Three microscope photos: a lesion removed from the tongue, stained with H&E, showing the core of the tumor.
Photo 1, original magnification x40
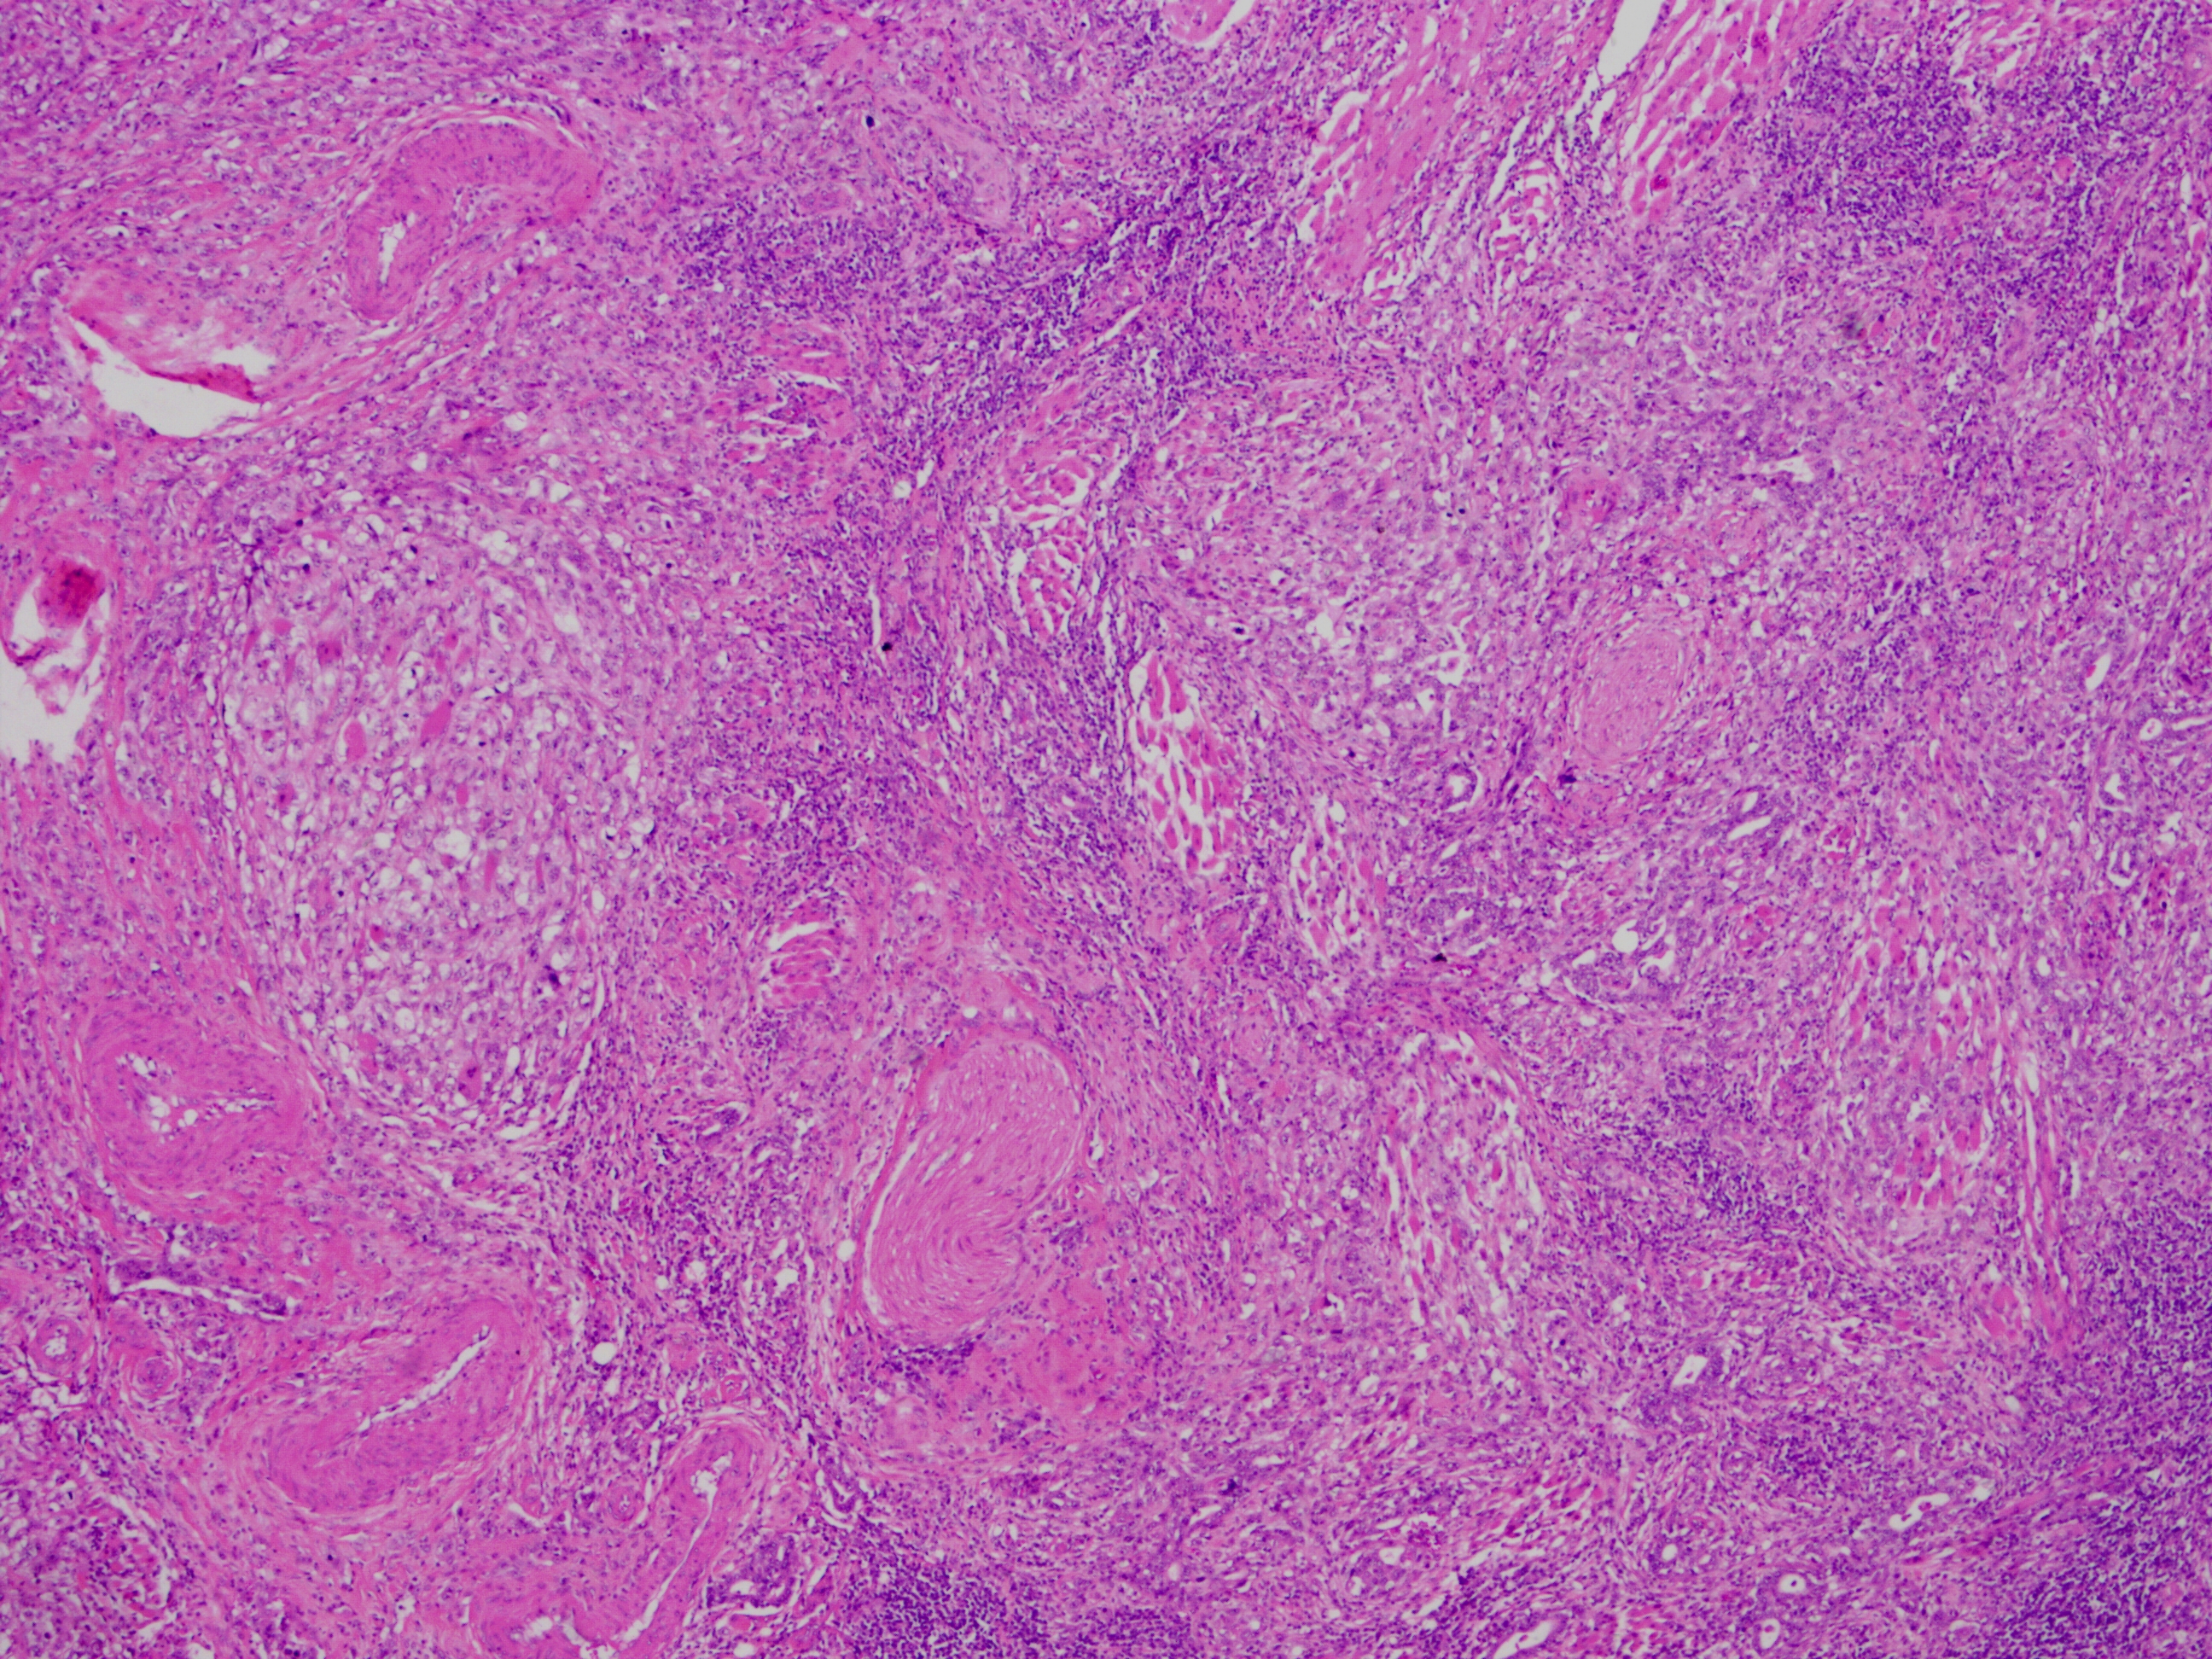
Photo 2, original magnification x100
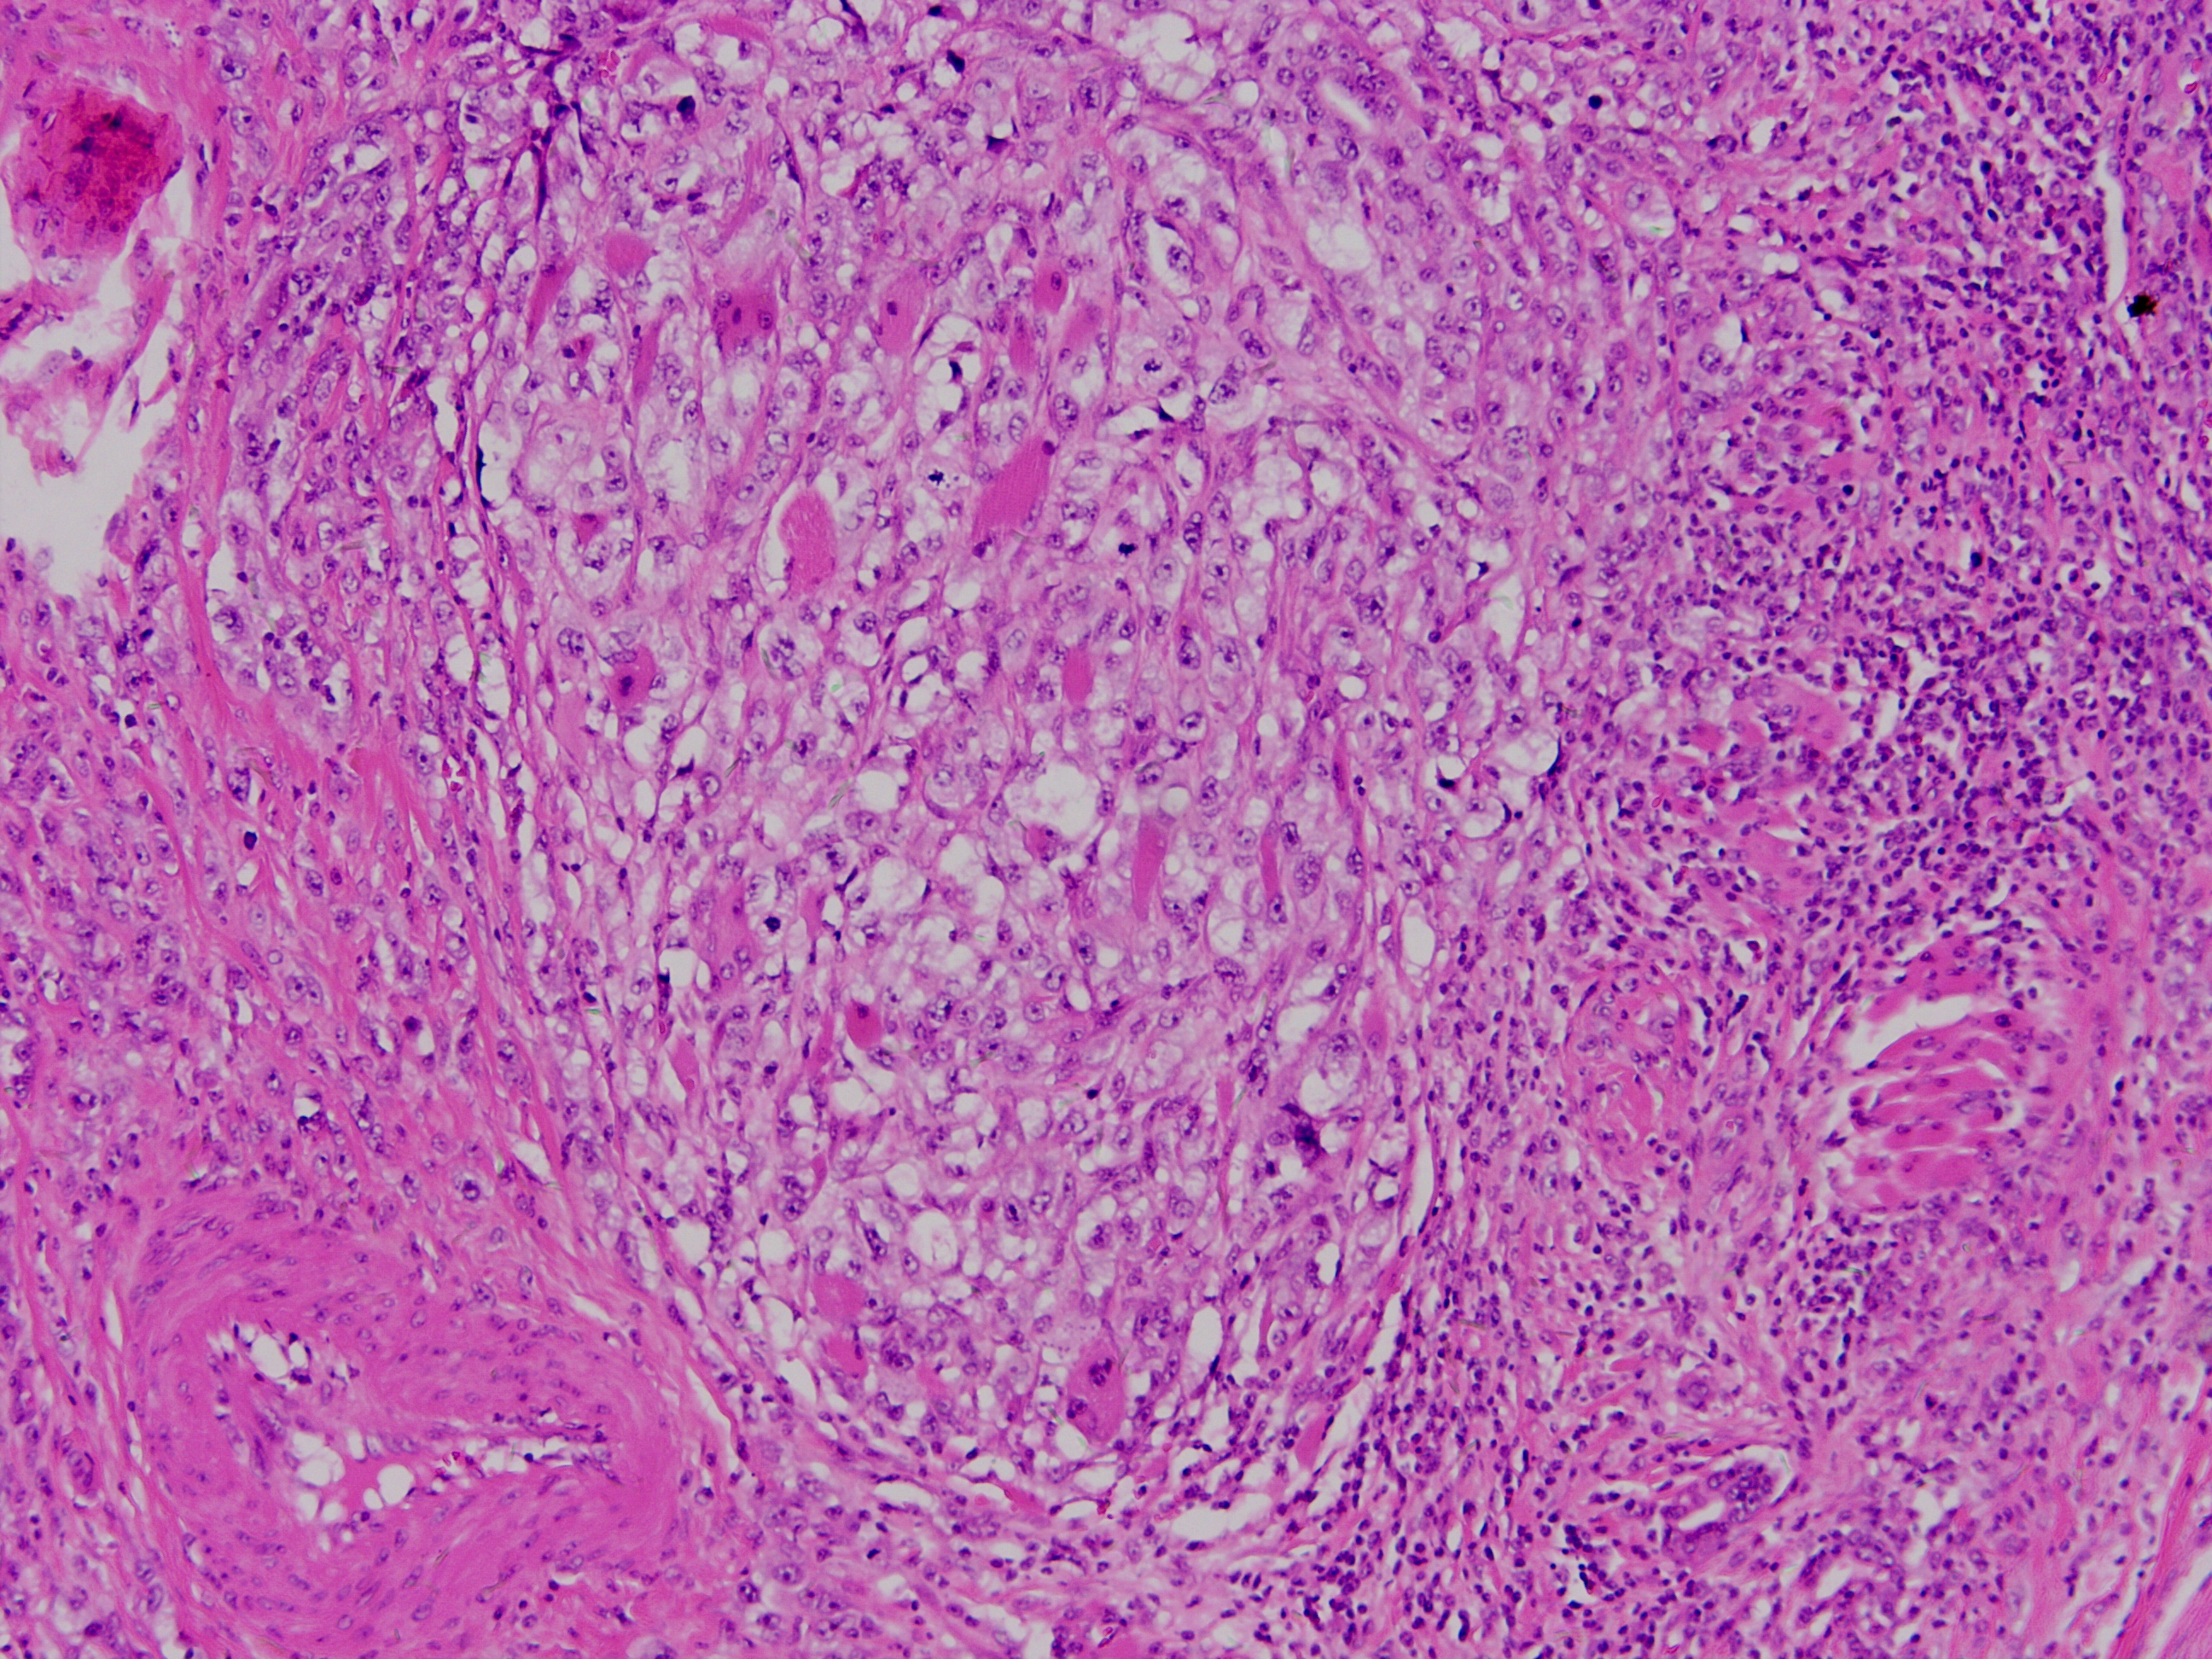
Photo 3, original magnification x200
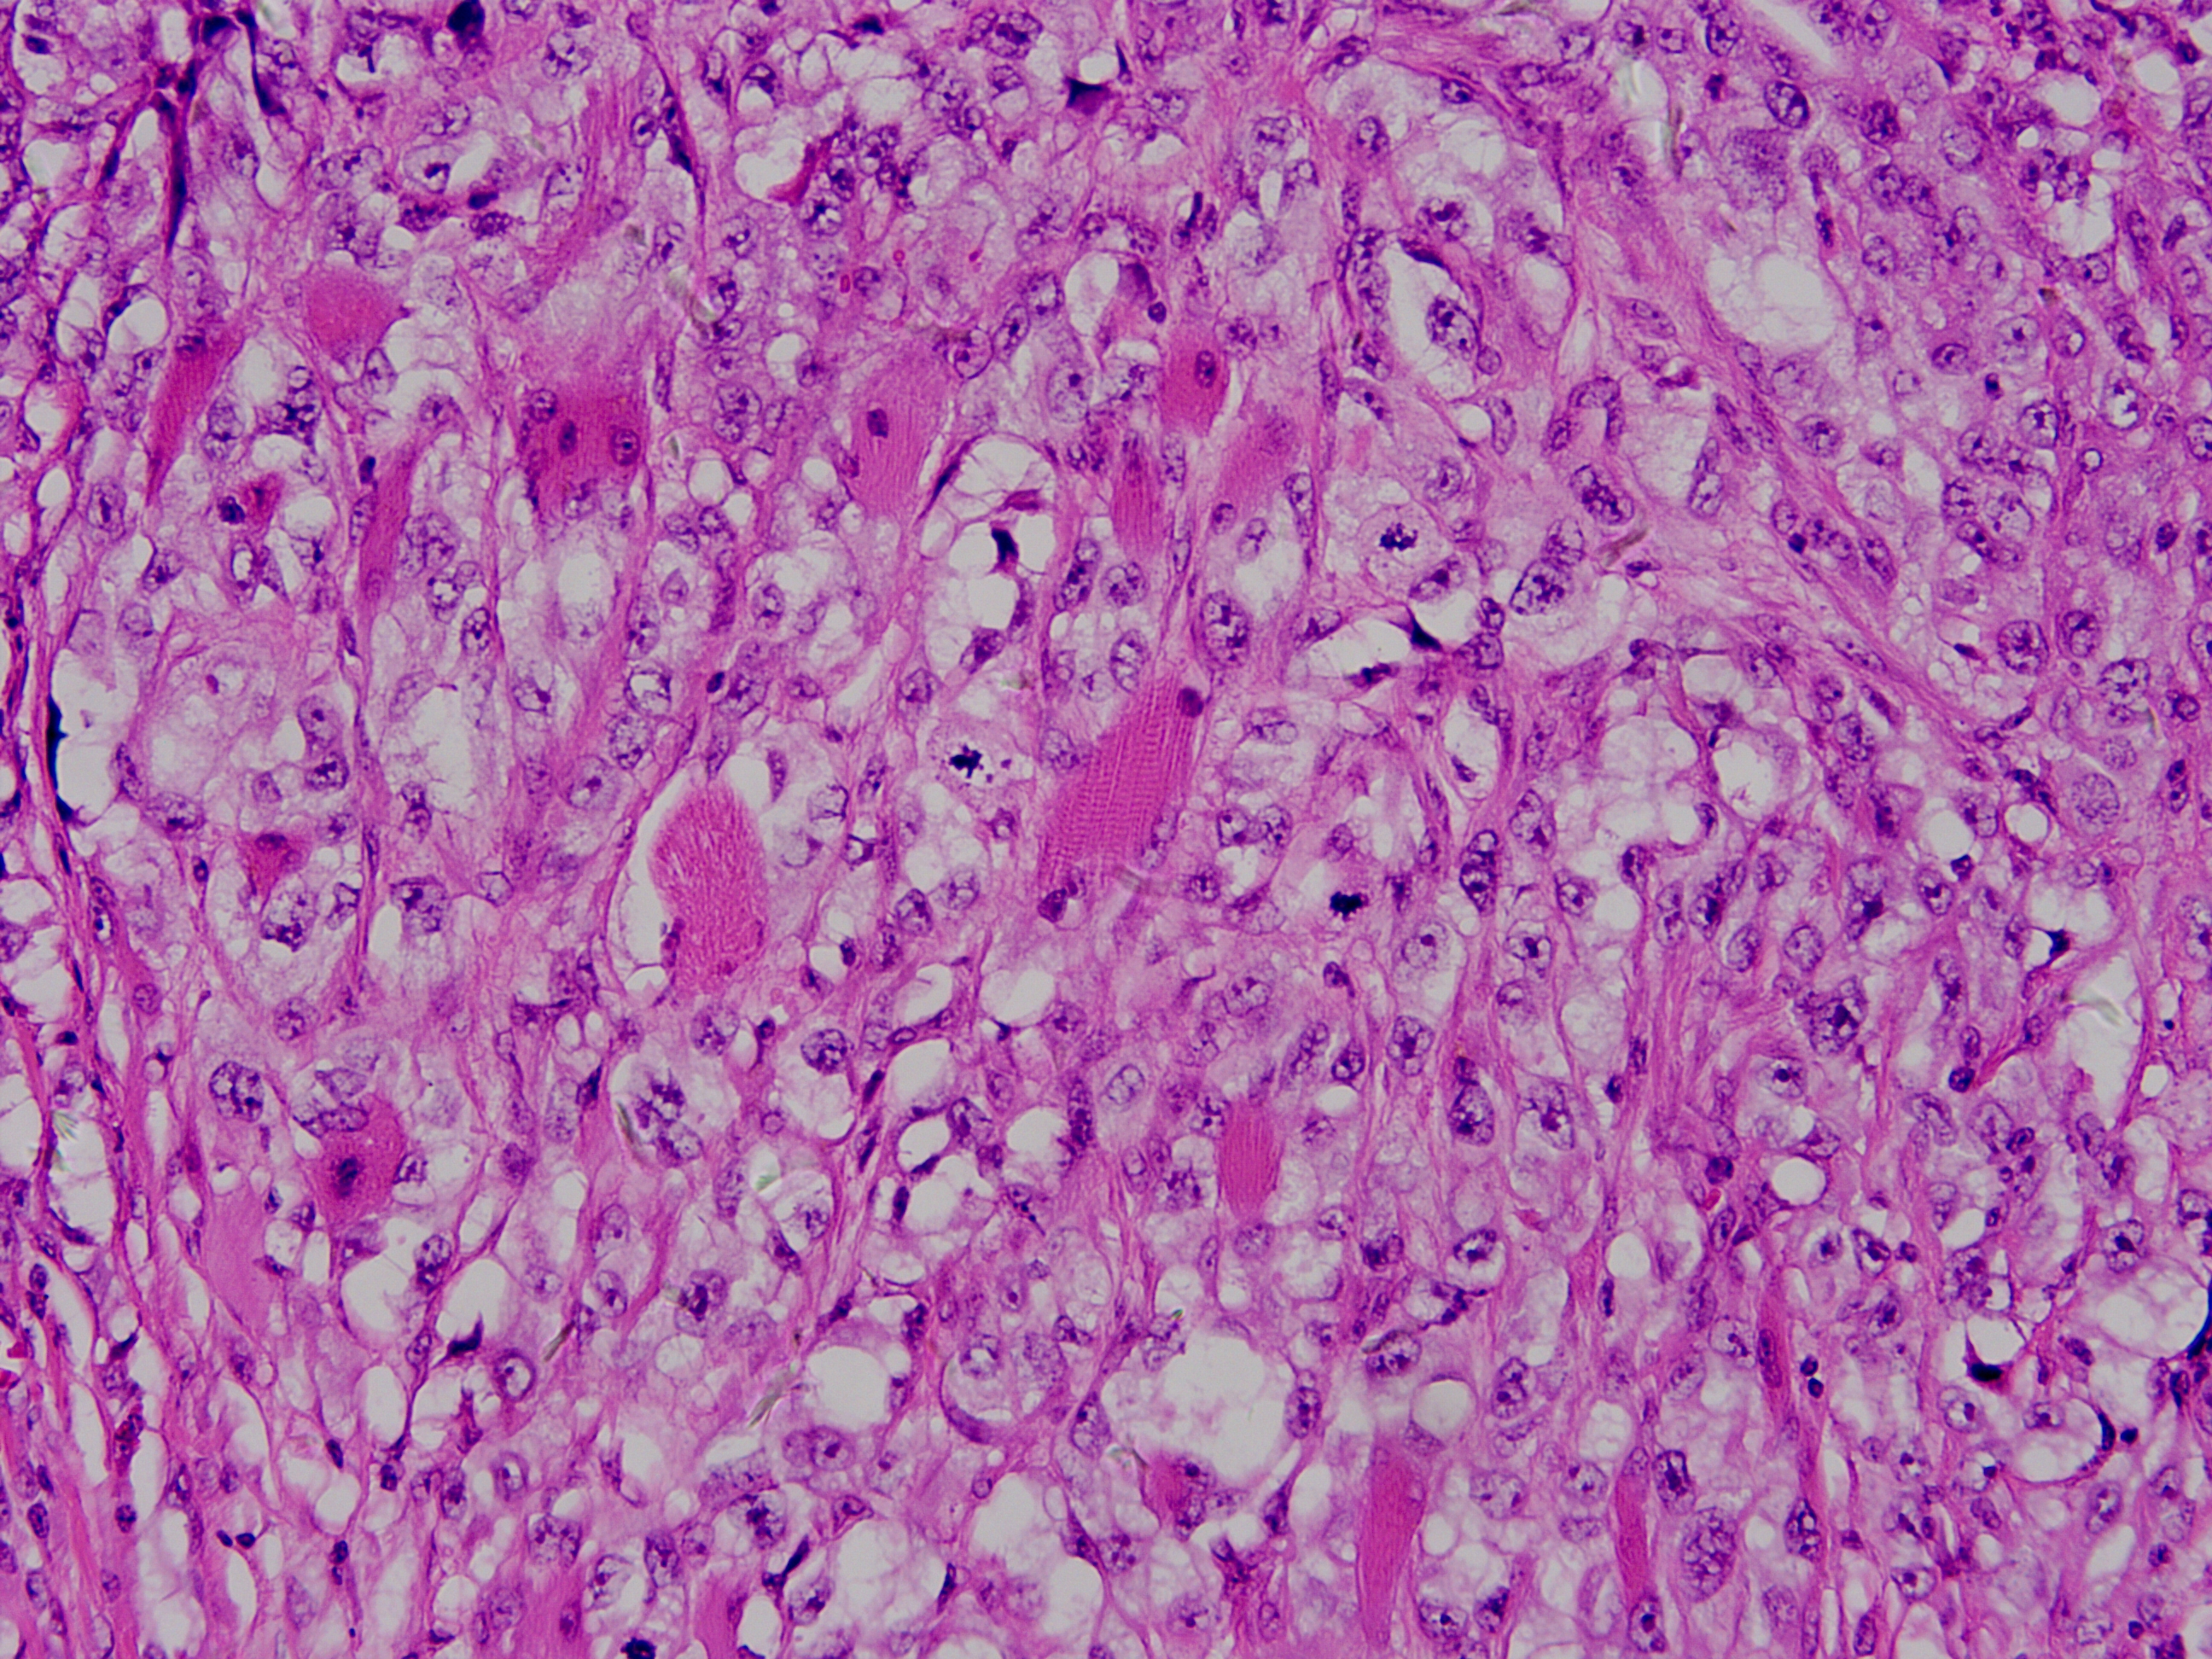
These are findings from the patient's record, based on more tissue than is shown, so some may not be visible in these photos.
The tumor was diagnosed as moderately differentiated oral squamous cell carcinoma. Recorded findings include metastasis to head and neck lymph nodes. The record does not list vascular invasion or perineural invasion. The record gives the surgical margin as clear of tumor.